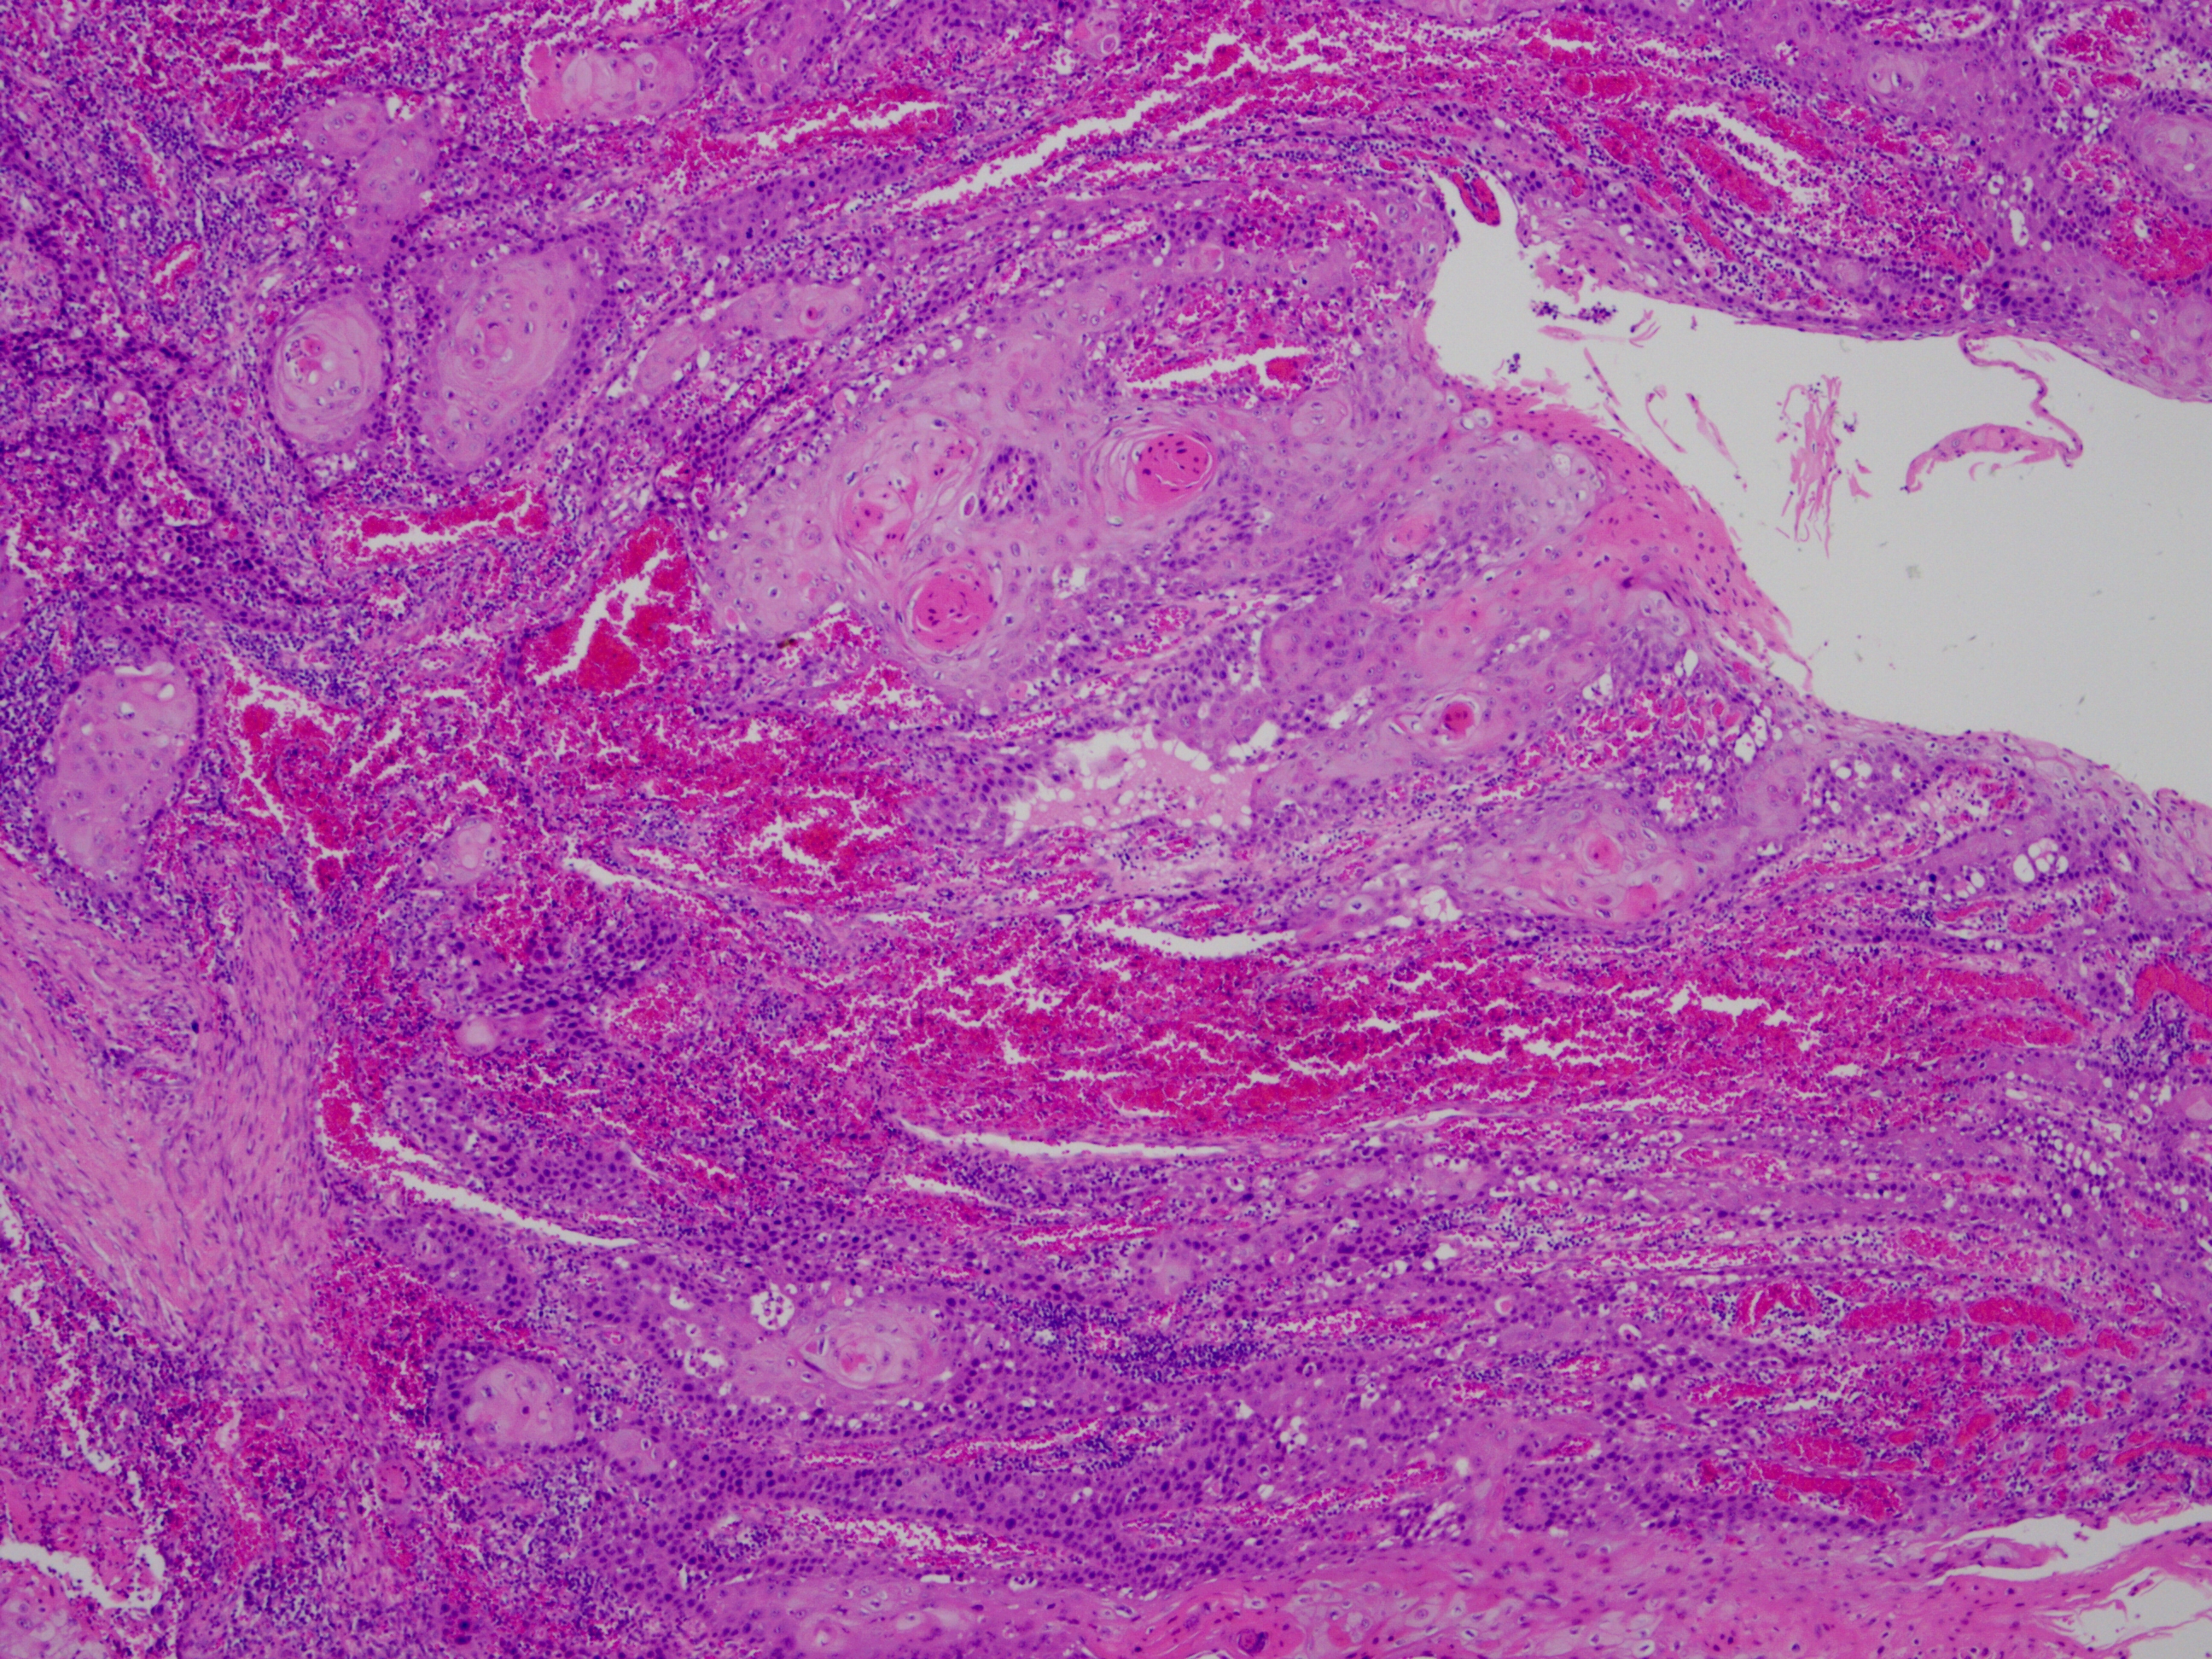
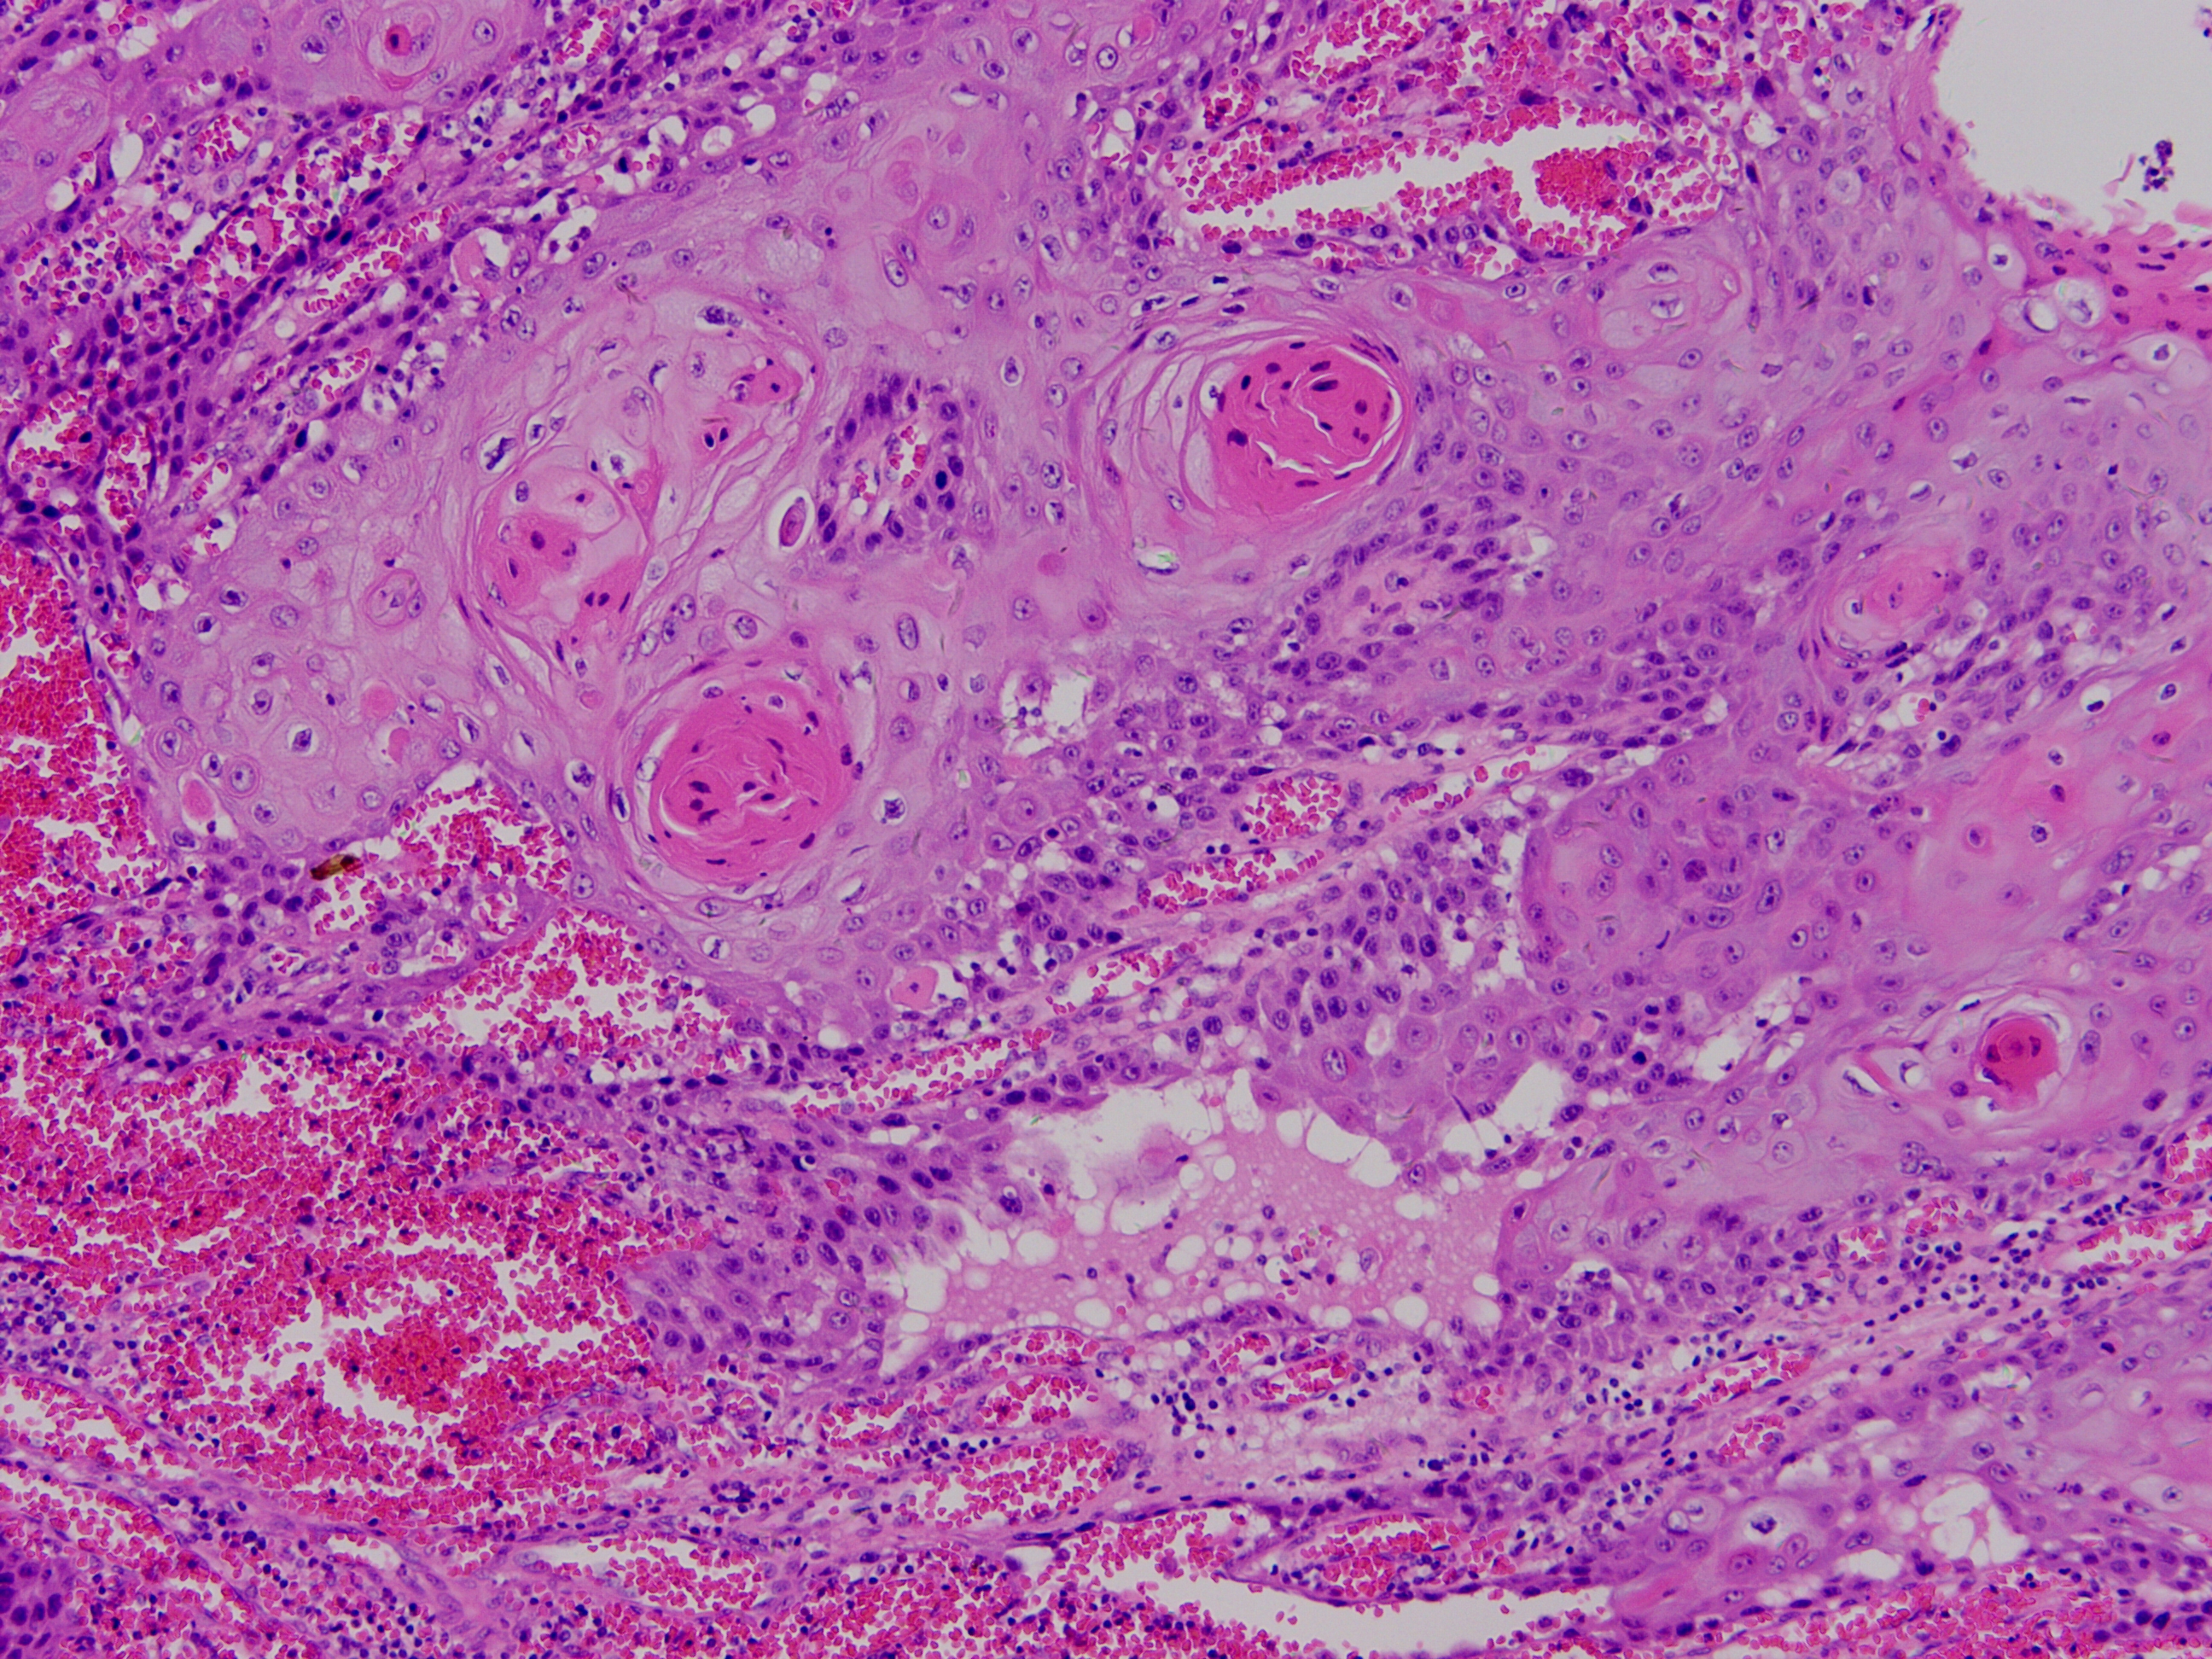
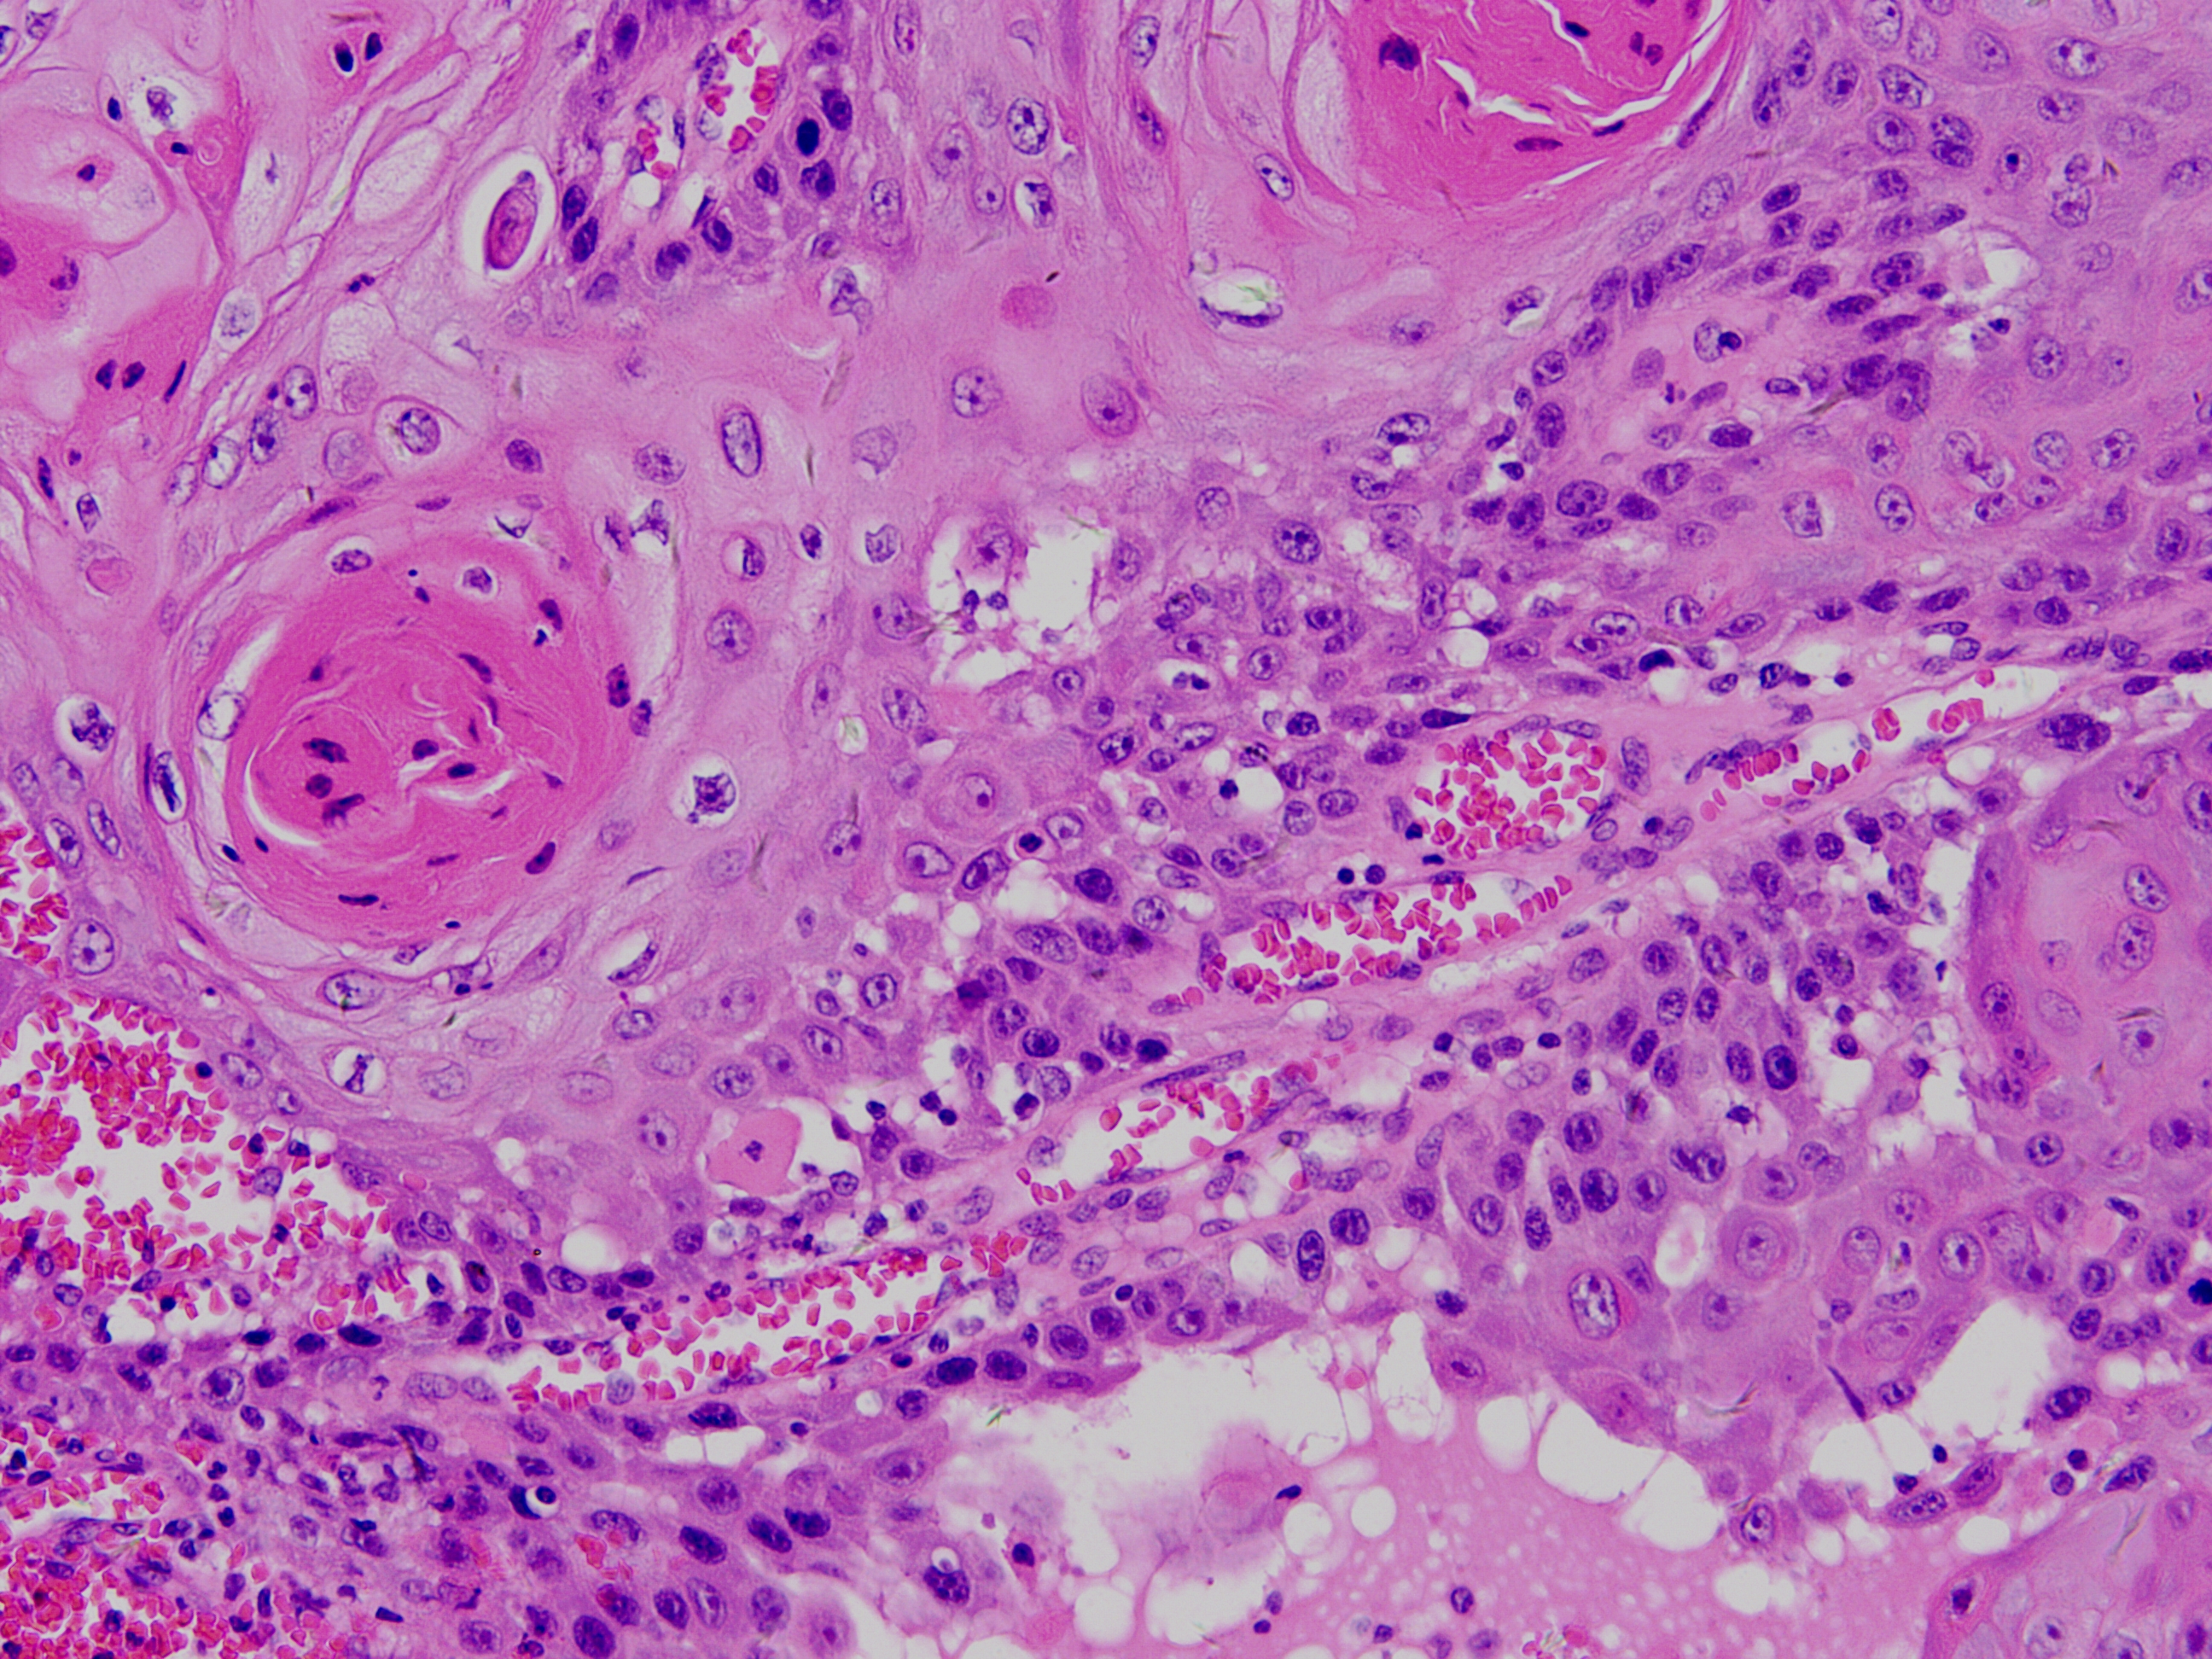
Three microscope photos using 4x, 10x and 20x objectives, in that order: a lesion removed from the oropharynx or palate, stained with H&E, showing the core of the tumor.
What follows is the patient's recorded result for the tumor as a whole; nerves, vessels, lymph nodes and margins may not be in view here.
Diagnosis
Well differentiated squamous cell carcinoma (G1).
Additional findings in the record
The record does not list vascular invasion, perineural invasion or lymph node metastasis. The record gives the resection margin as negative.